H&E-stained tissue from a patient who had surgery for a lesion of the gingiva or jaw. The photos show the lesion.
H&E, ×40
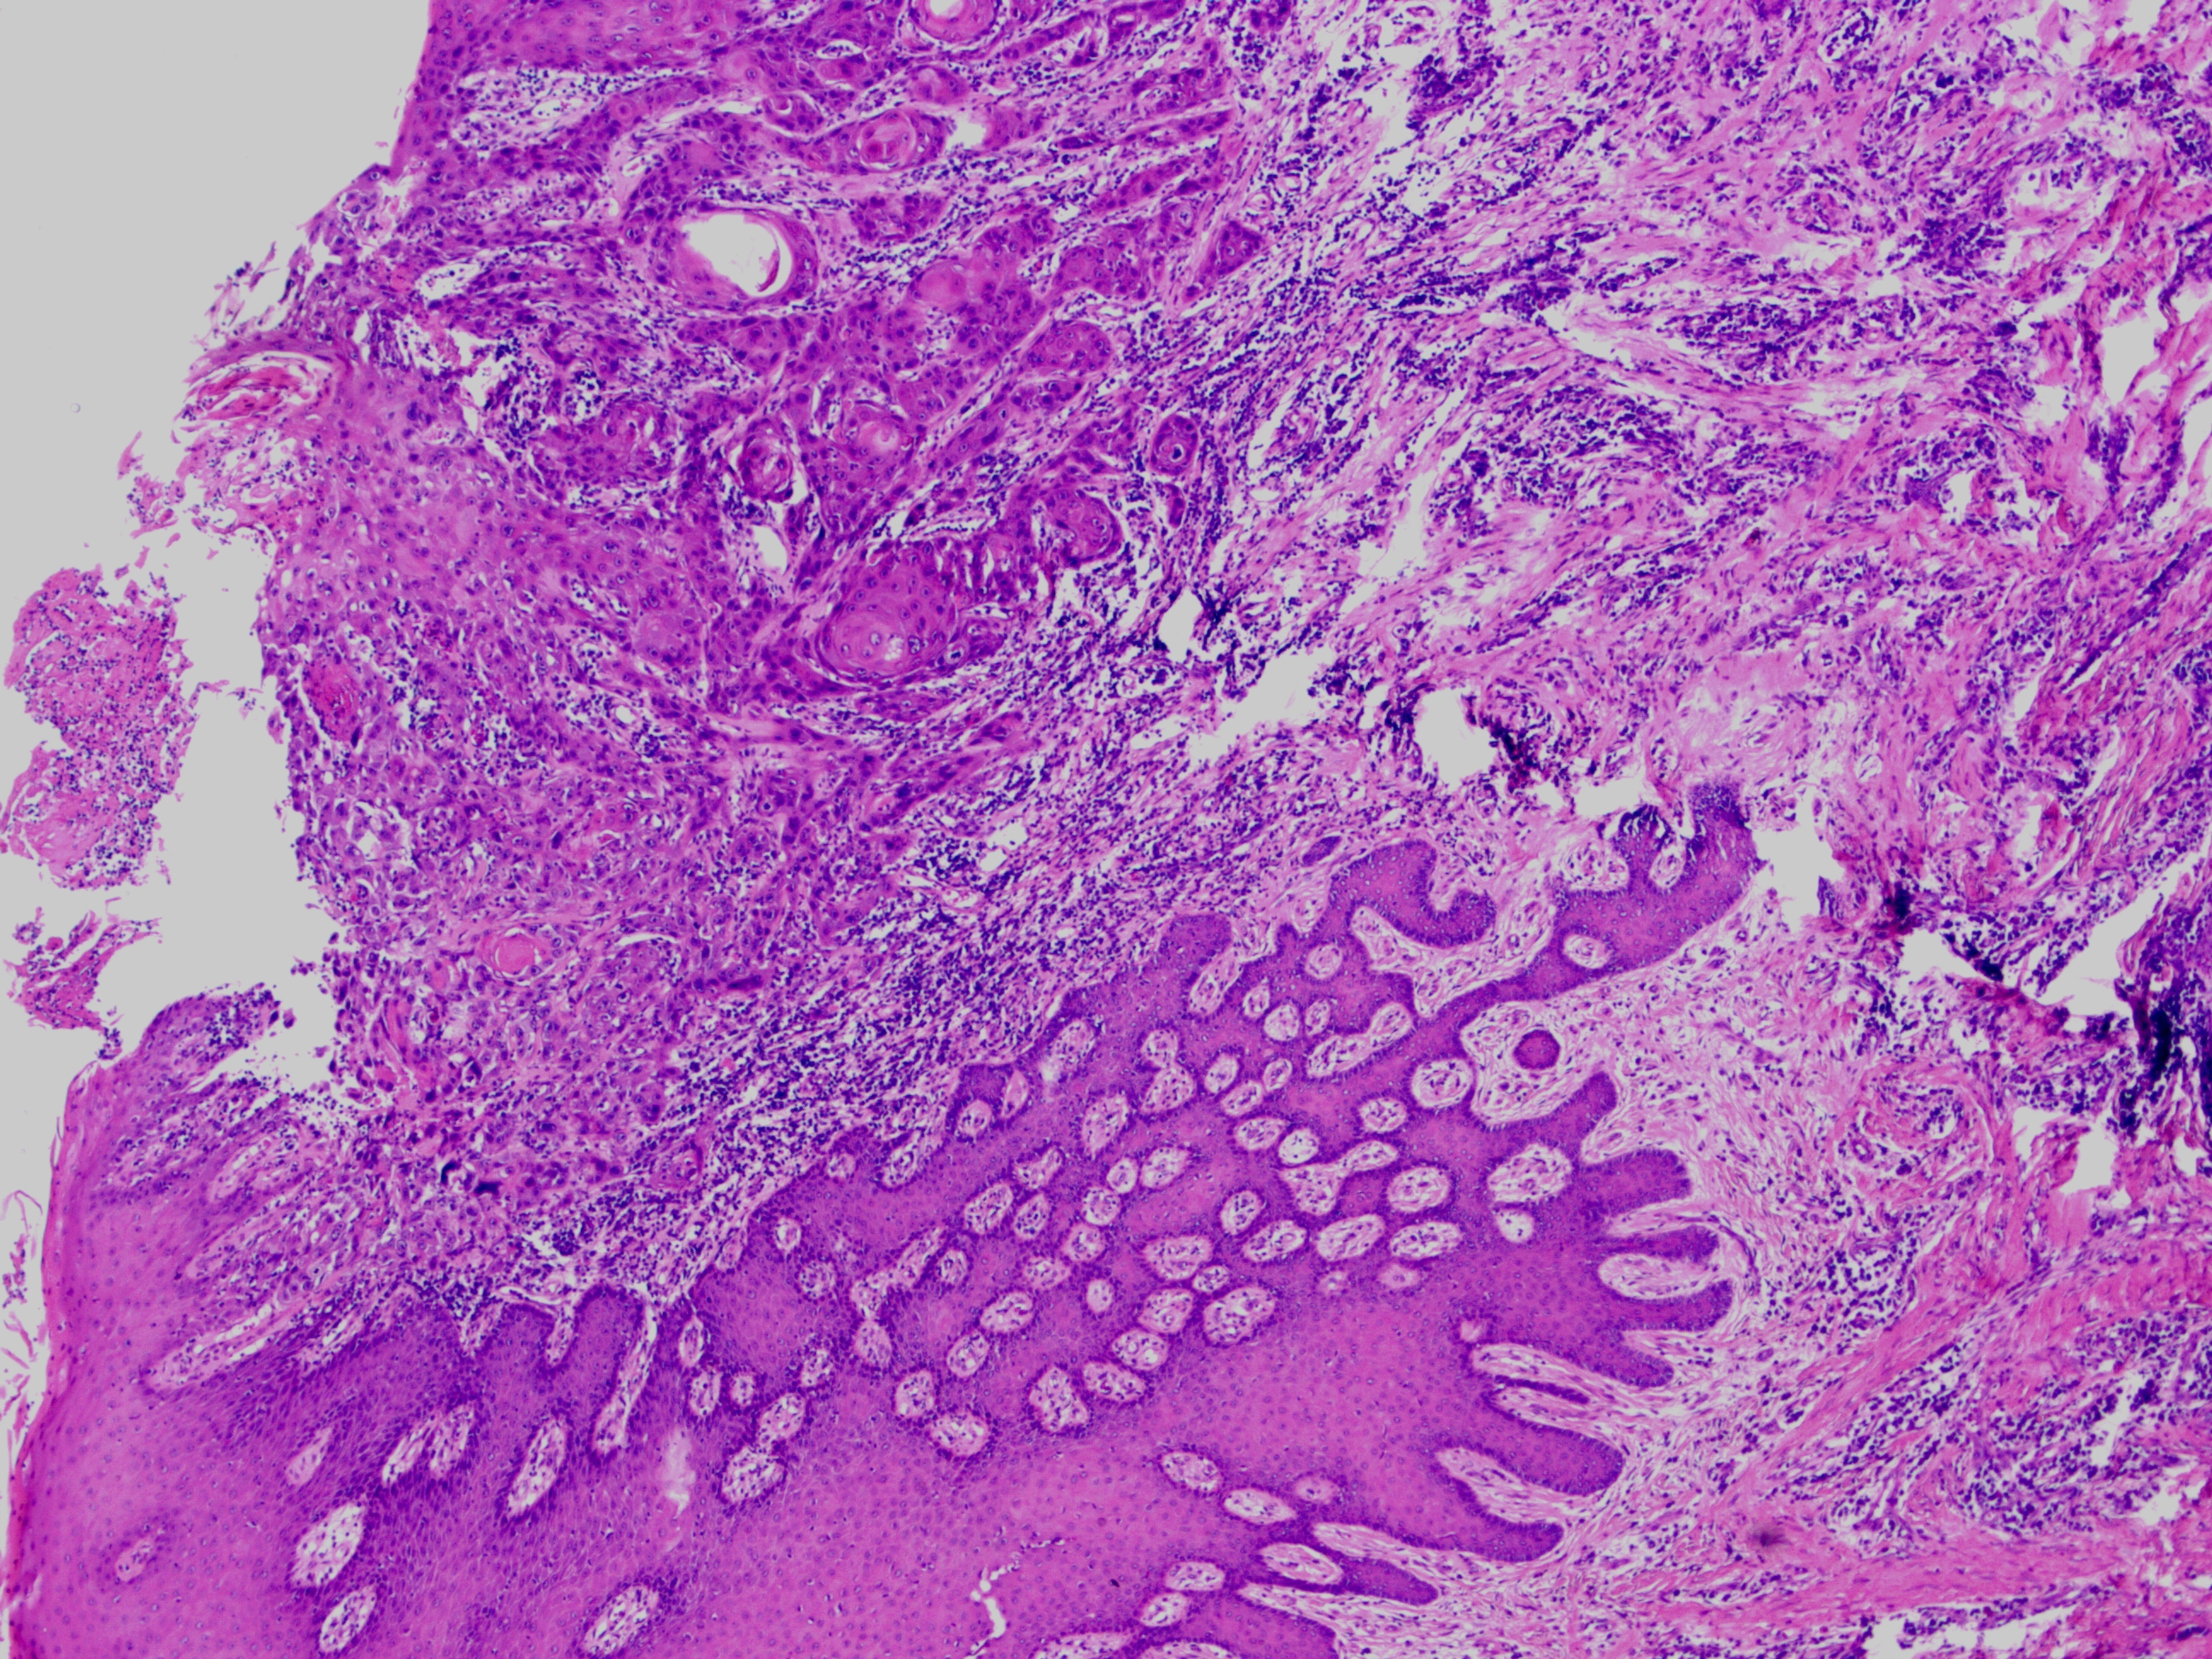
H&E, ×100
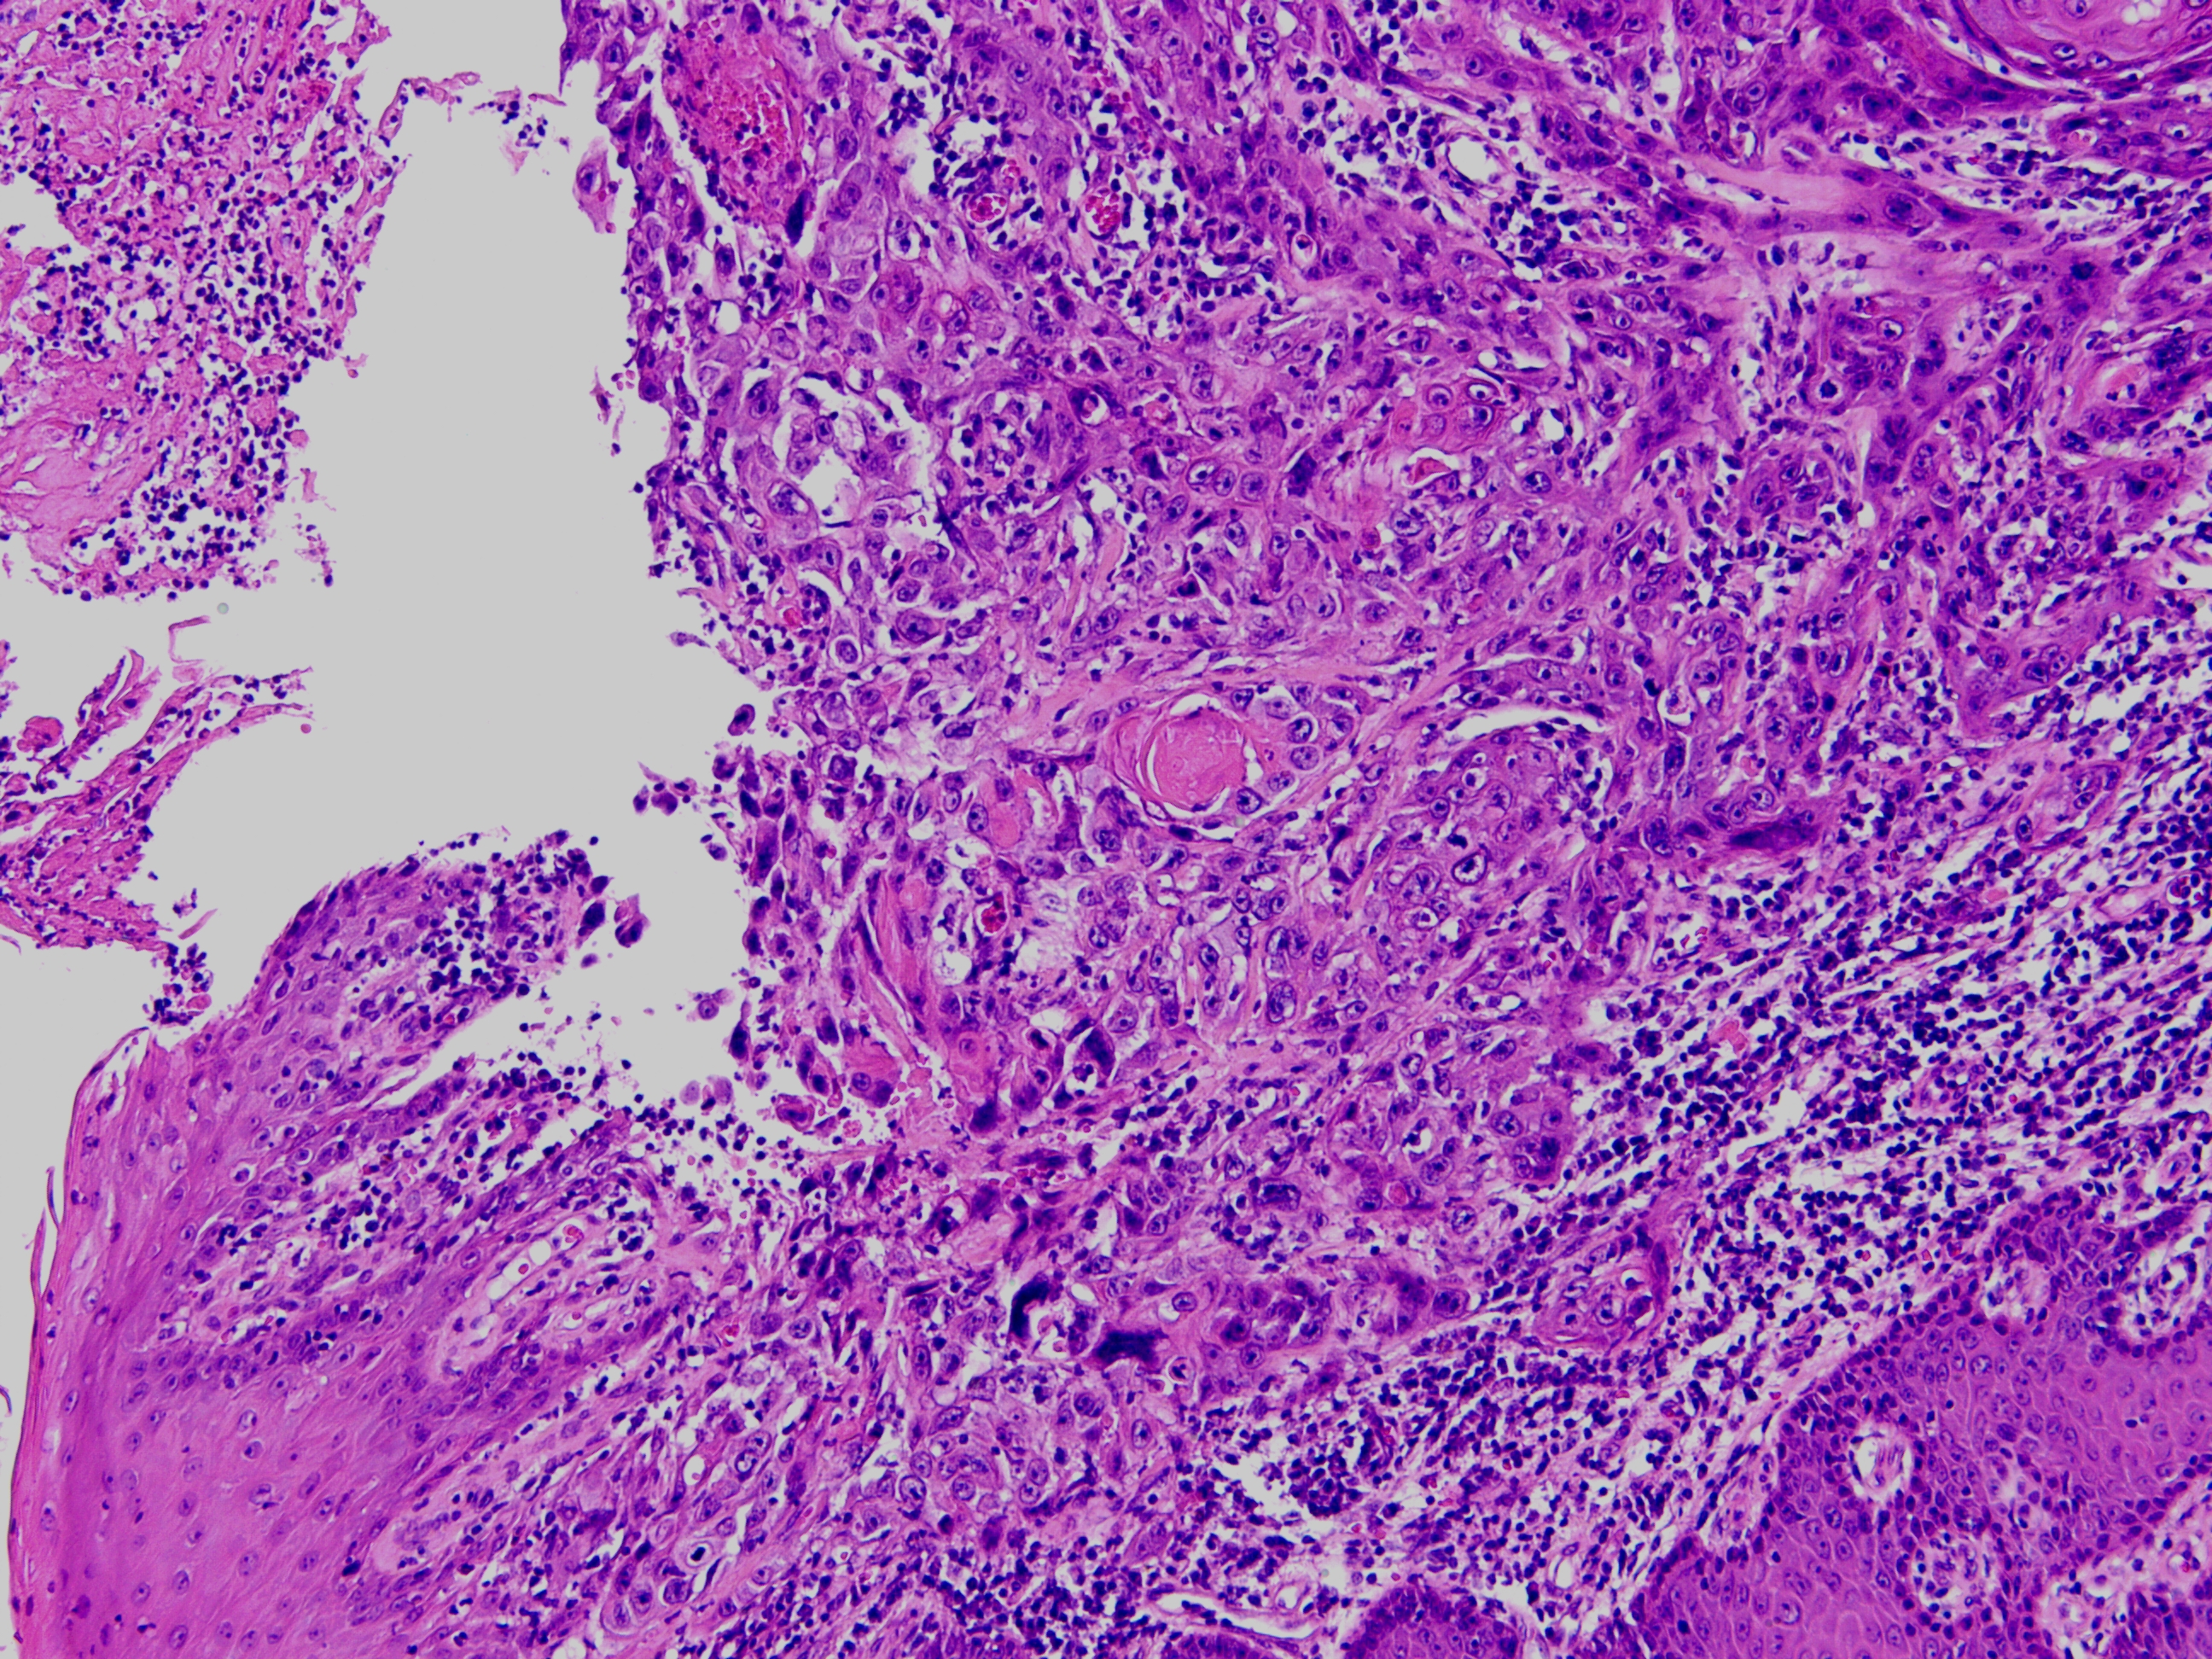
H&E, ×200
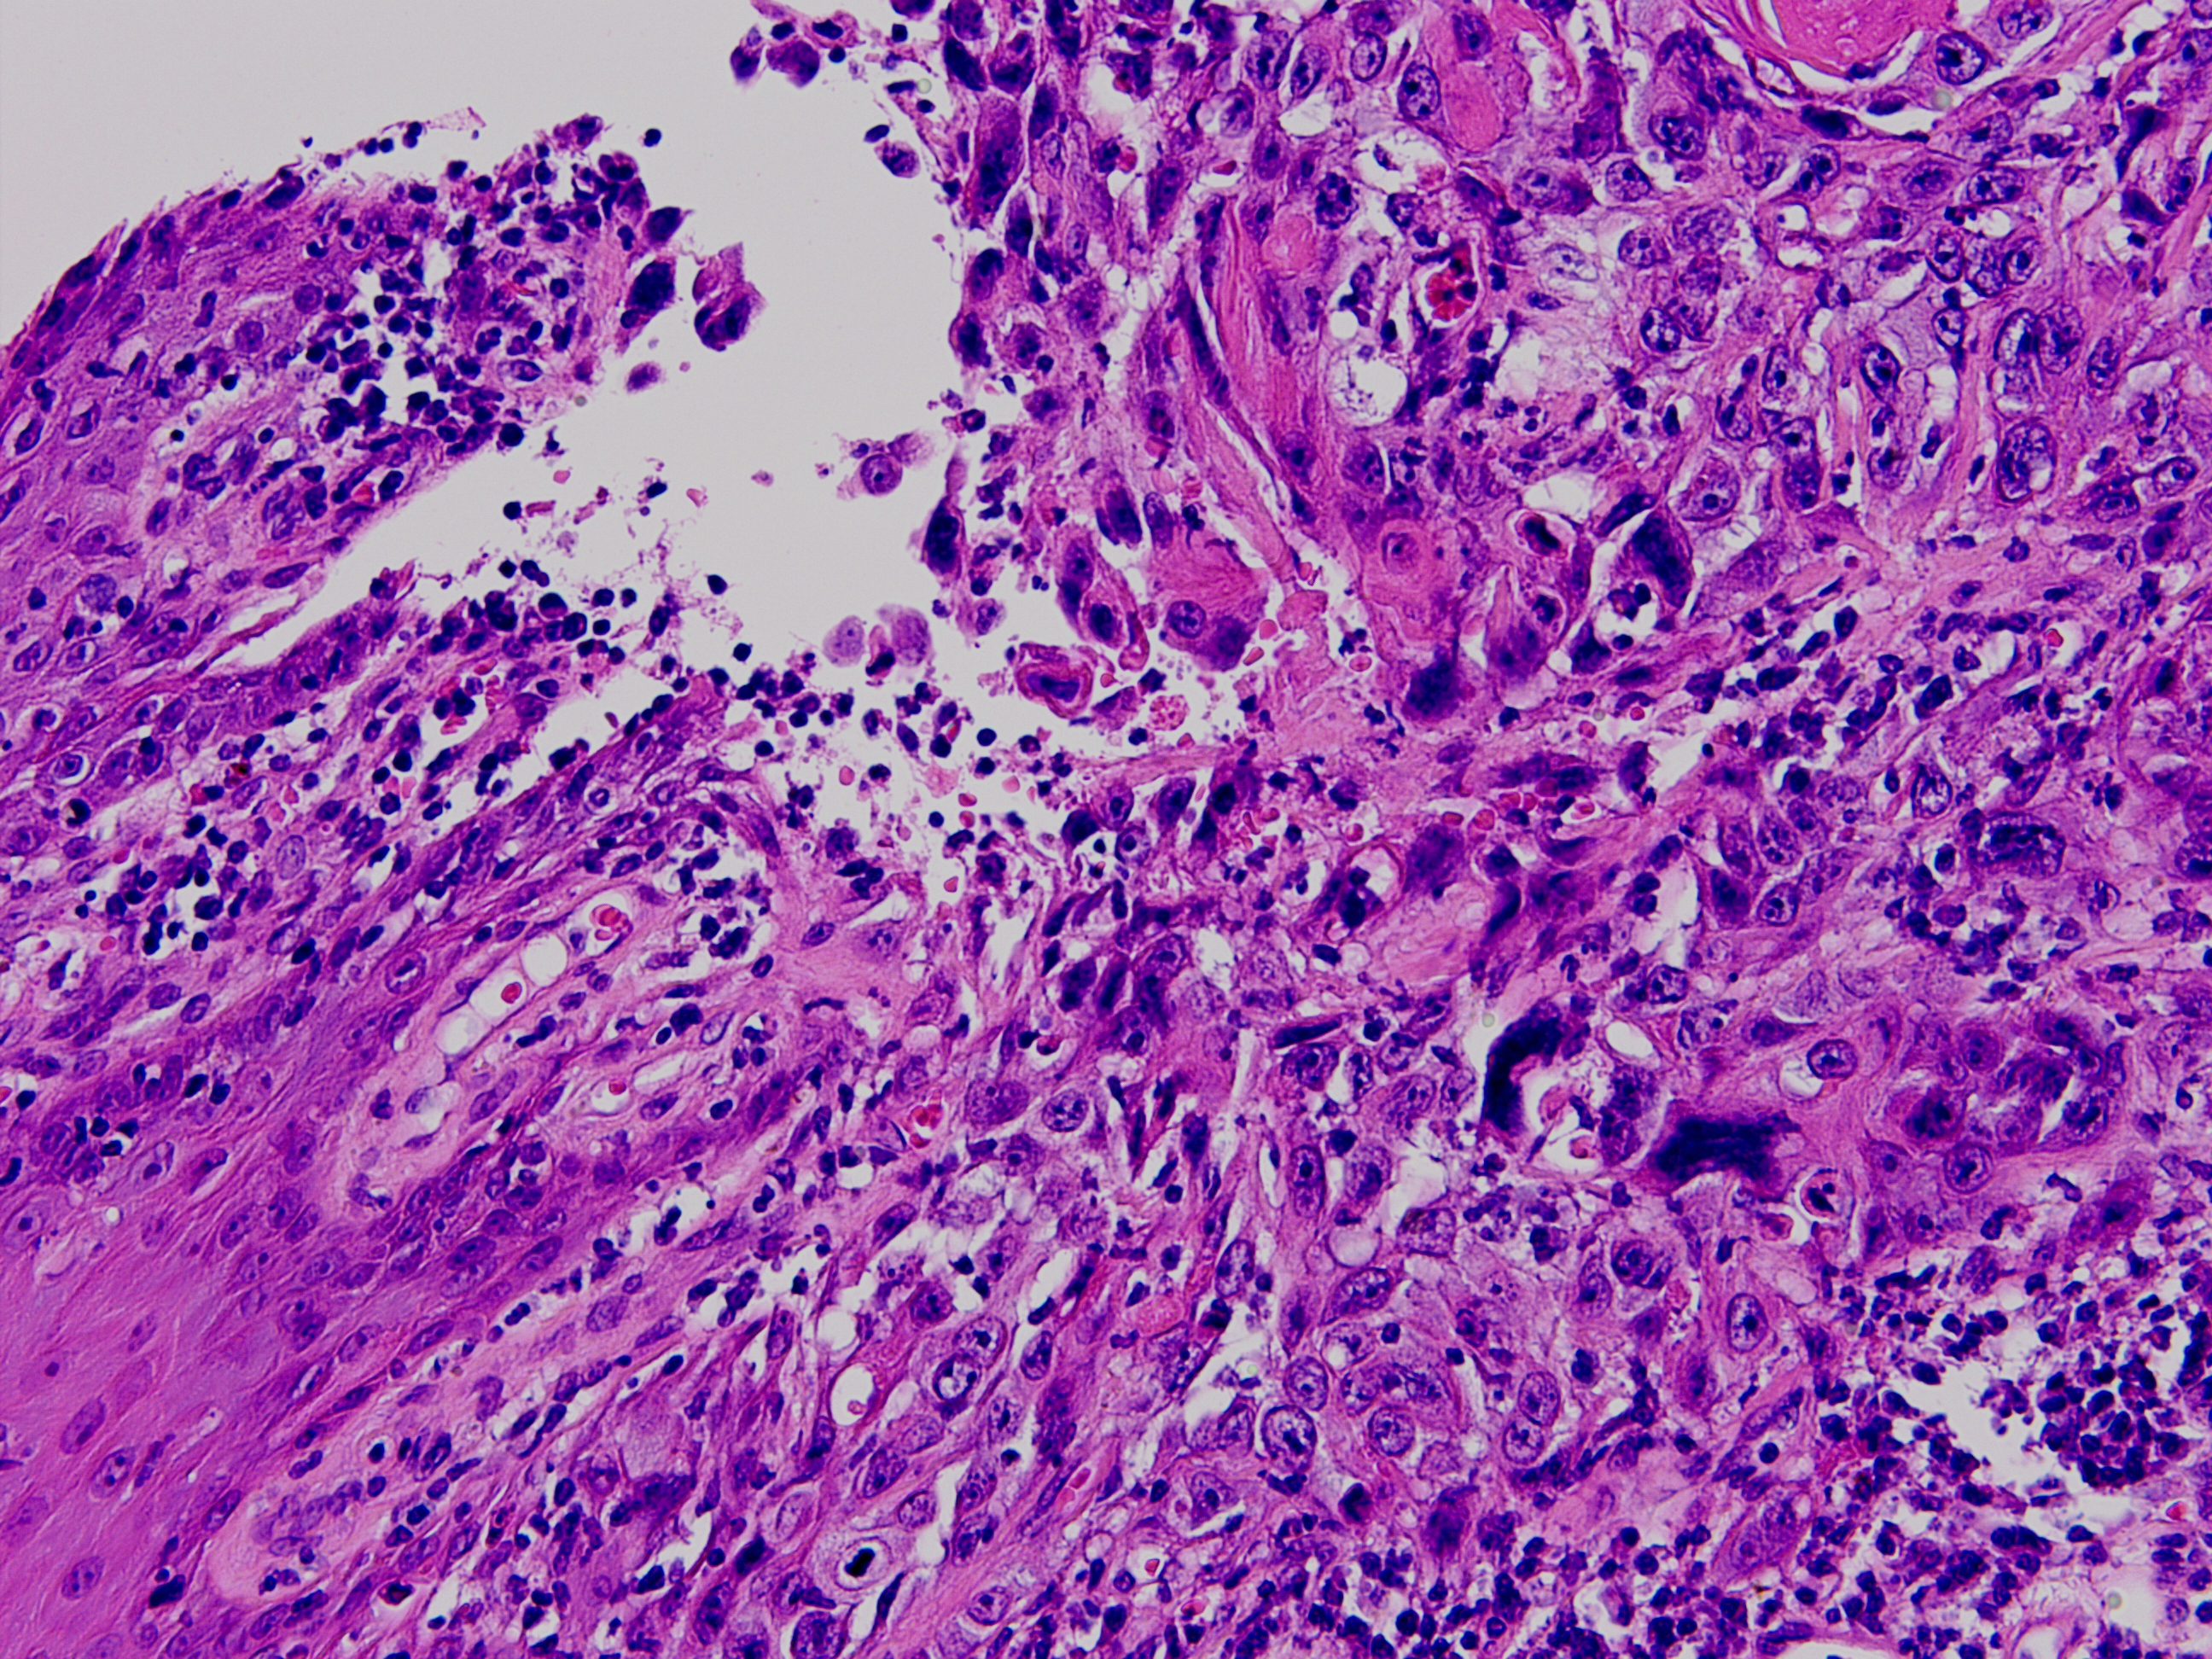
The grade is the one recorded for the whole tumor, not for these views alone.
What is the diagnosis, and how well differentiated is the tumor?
Moderately differentiated squamous cell carcinoma (G2).